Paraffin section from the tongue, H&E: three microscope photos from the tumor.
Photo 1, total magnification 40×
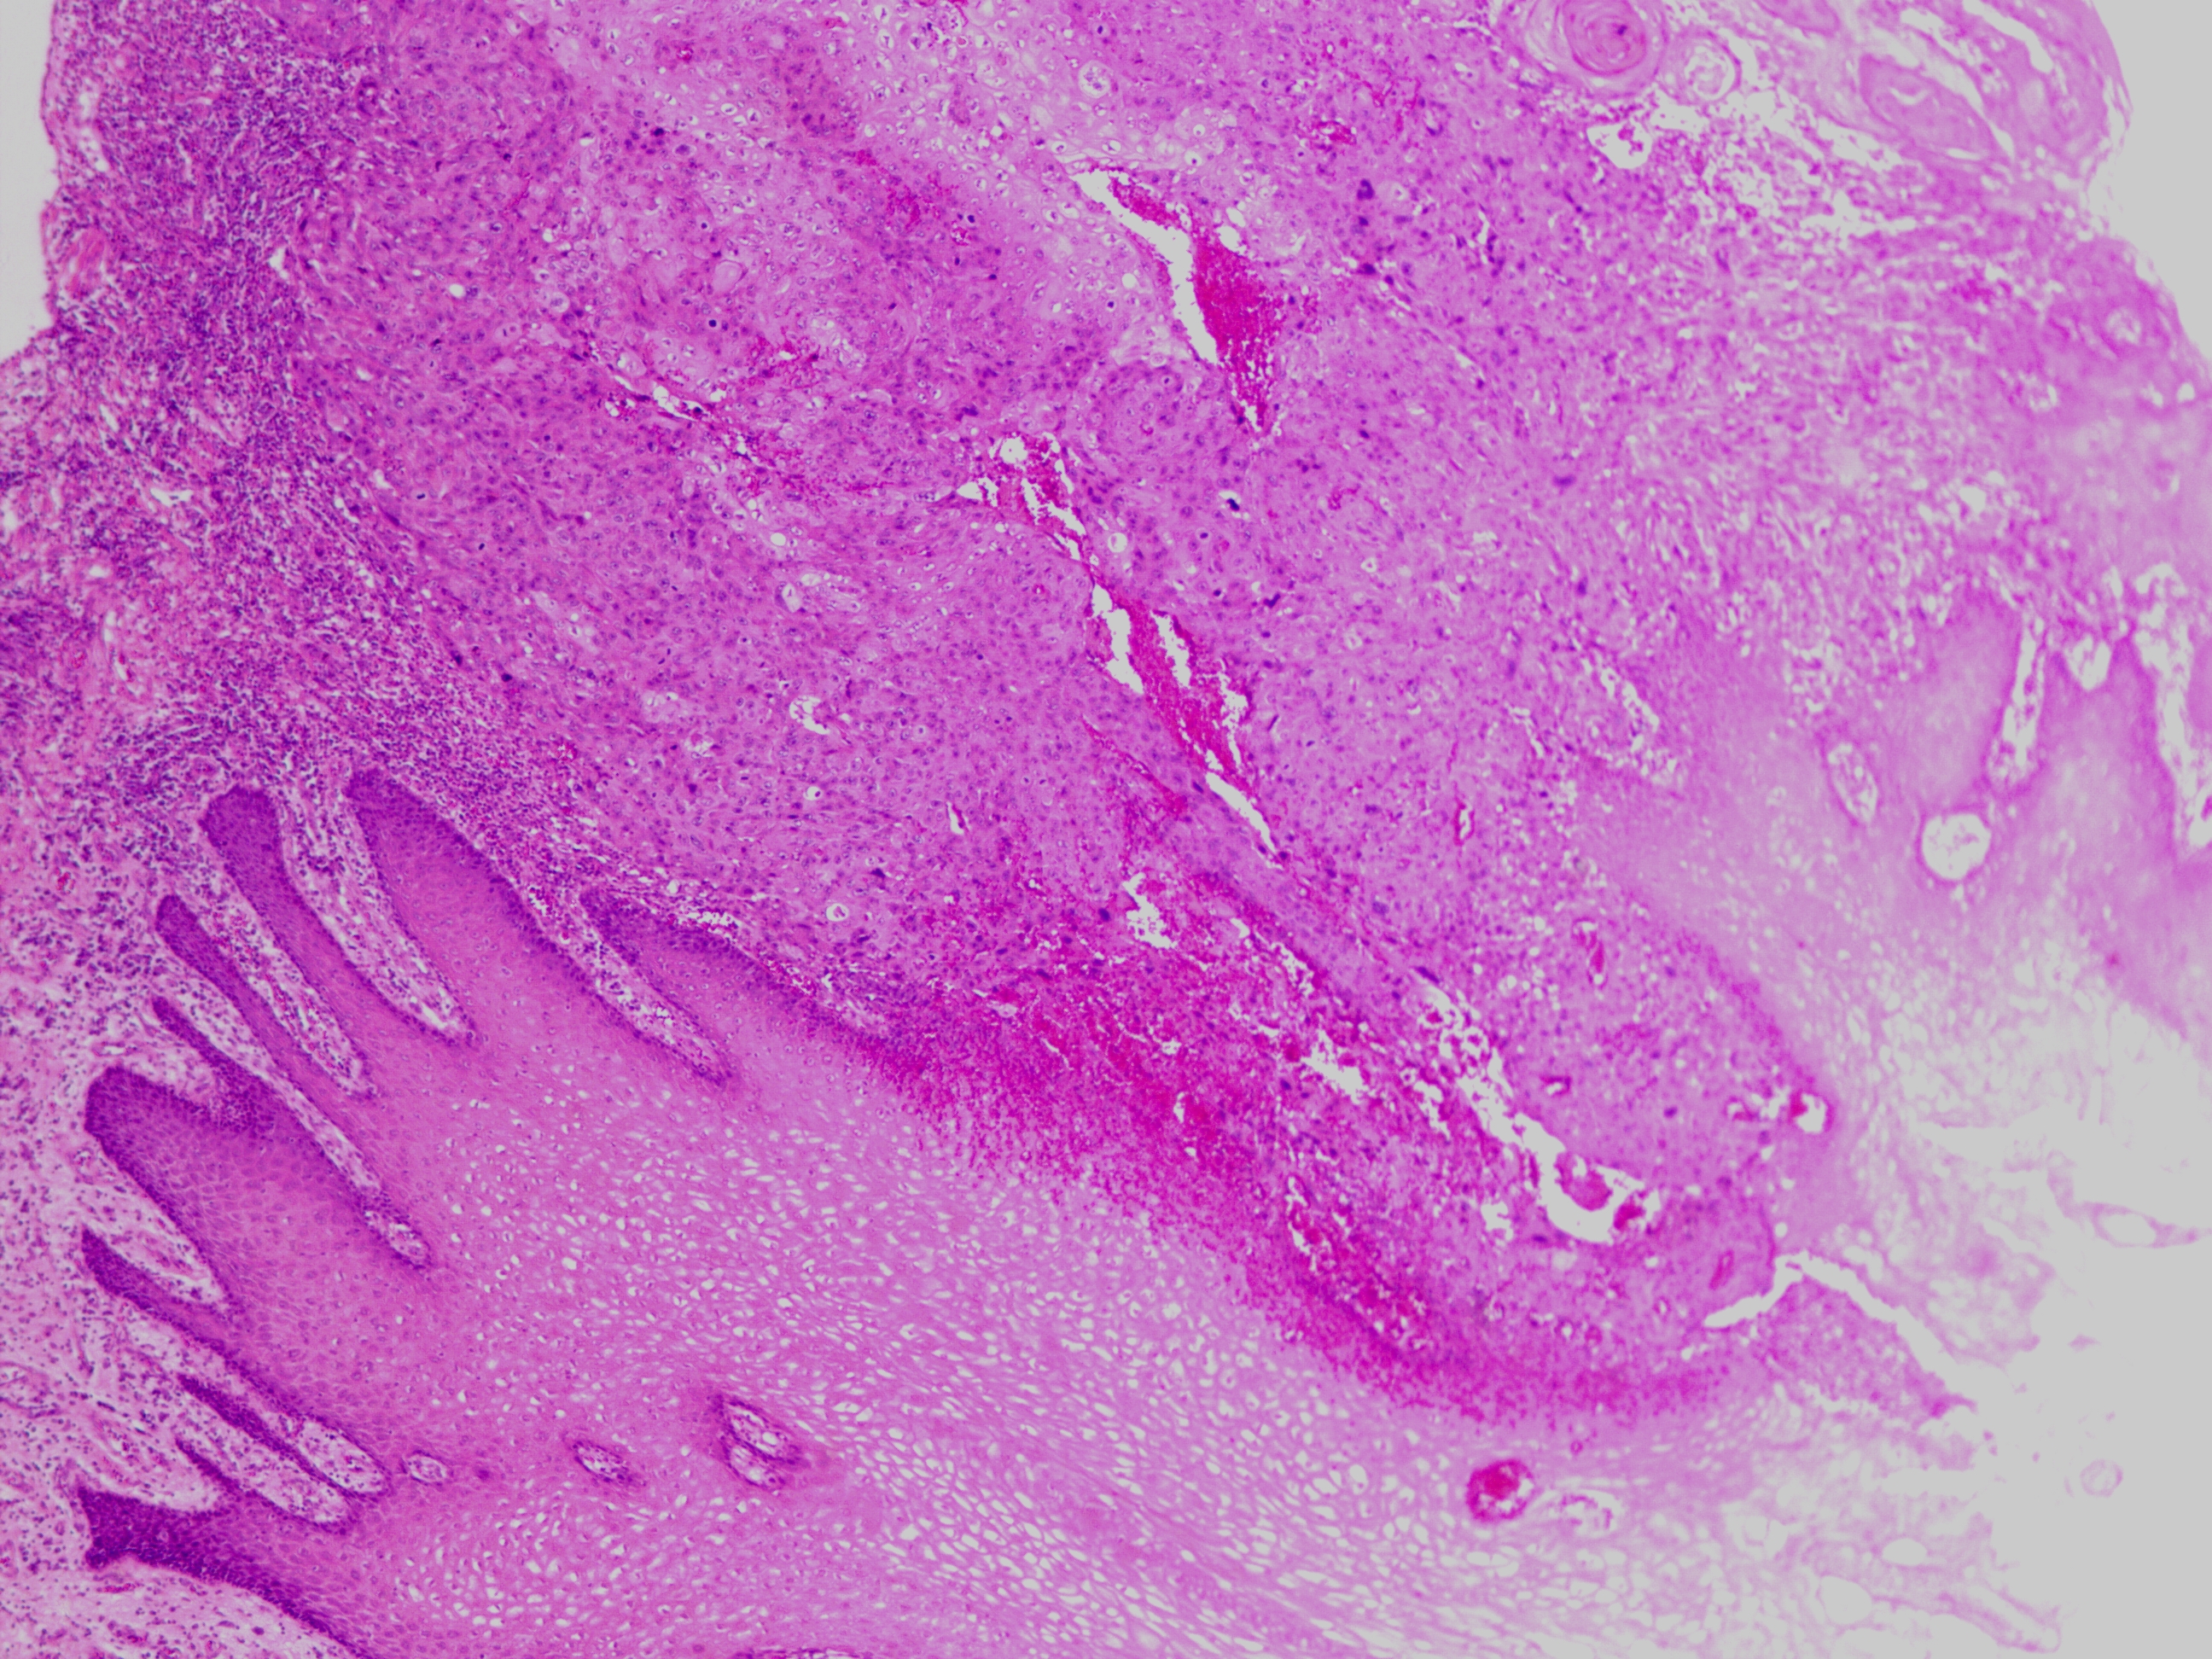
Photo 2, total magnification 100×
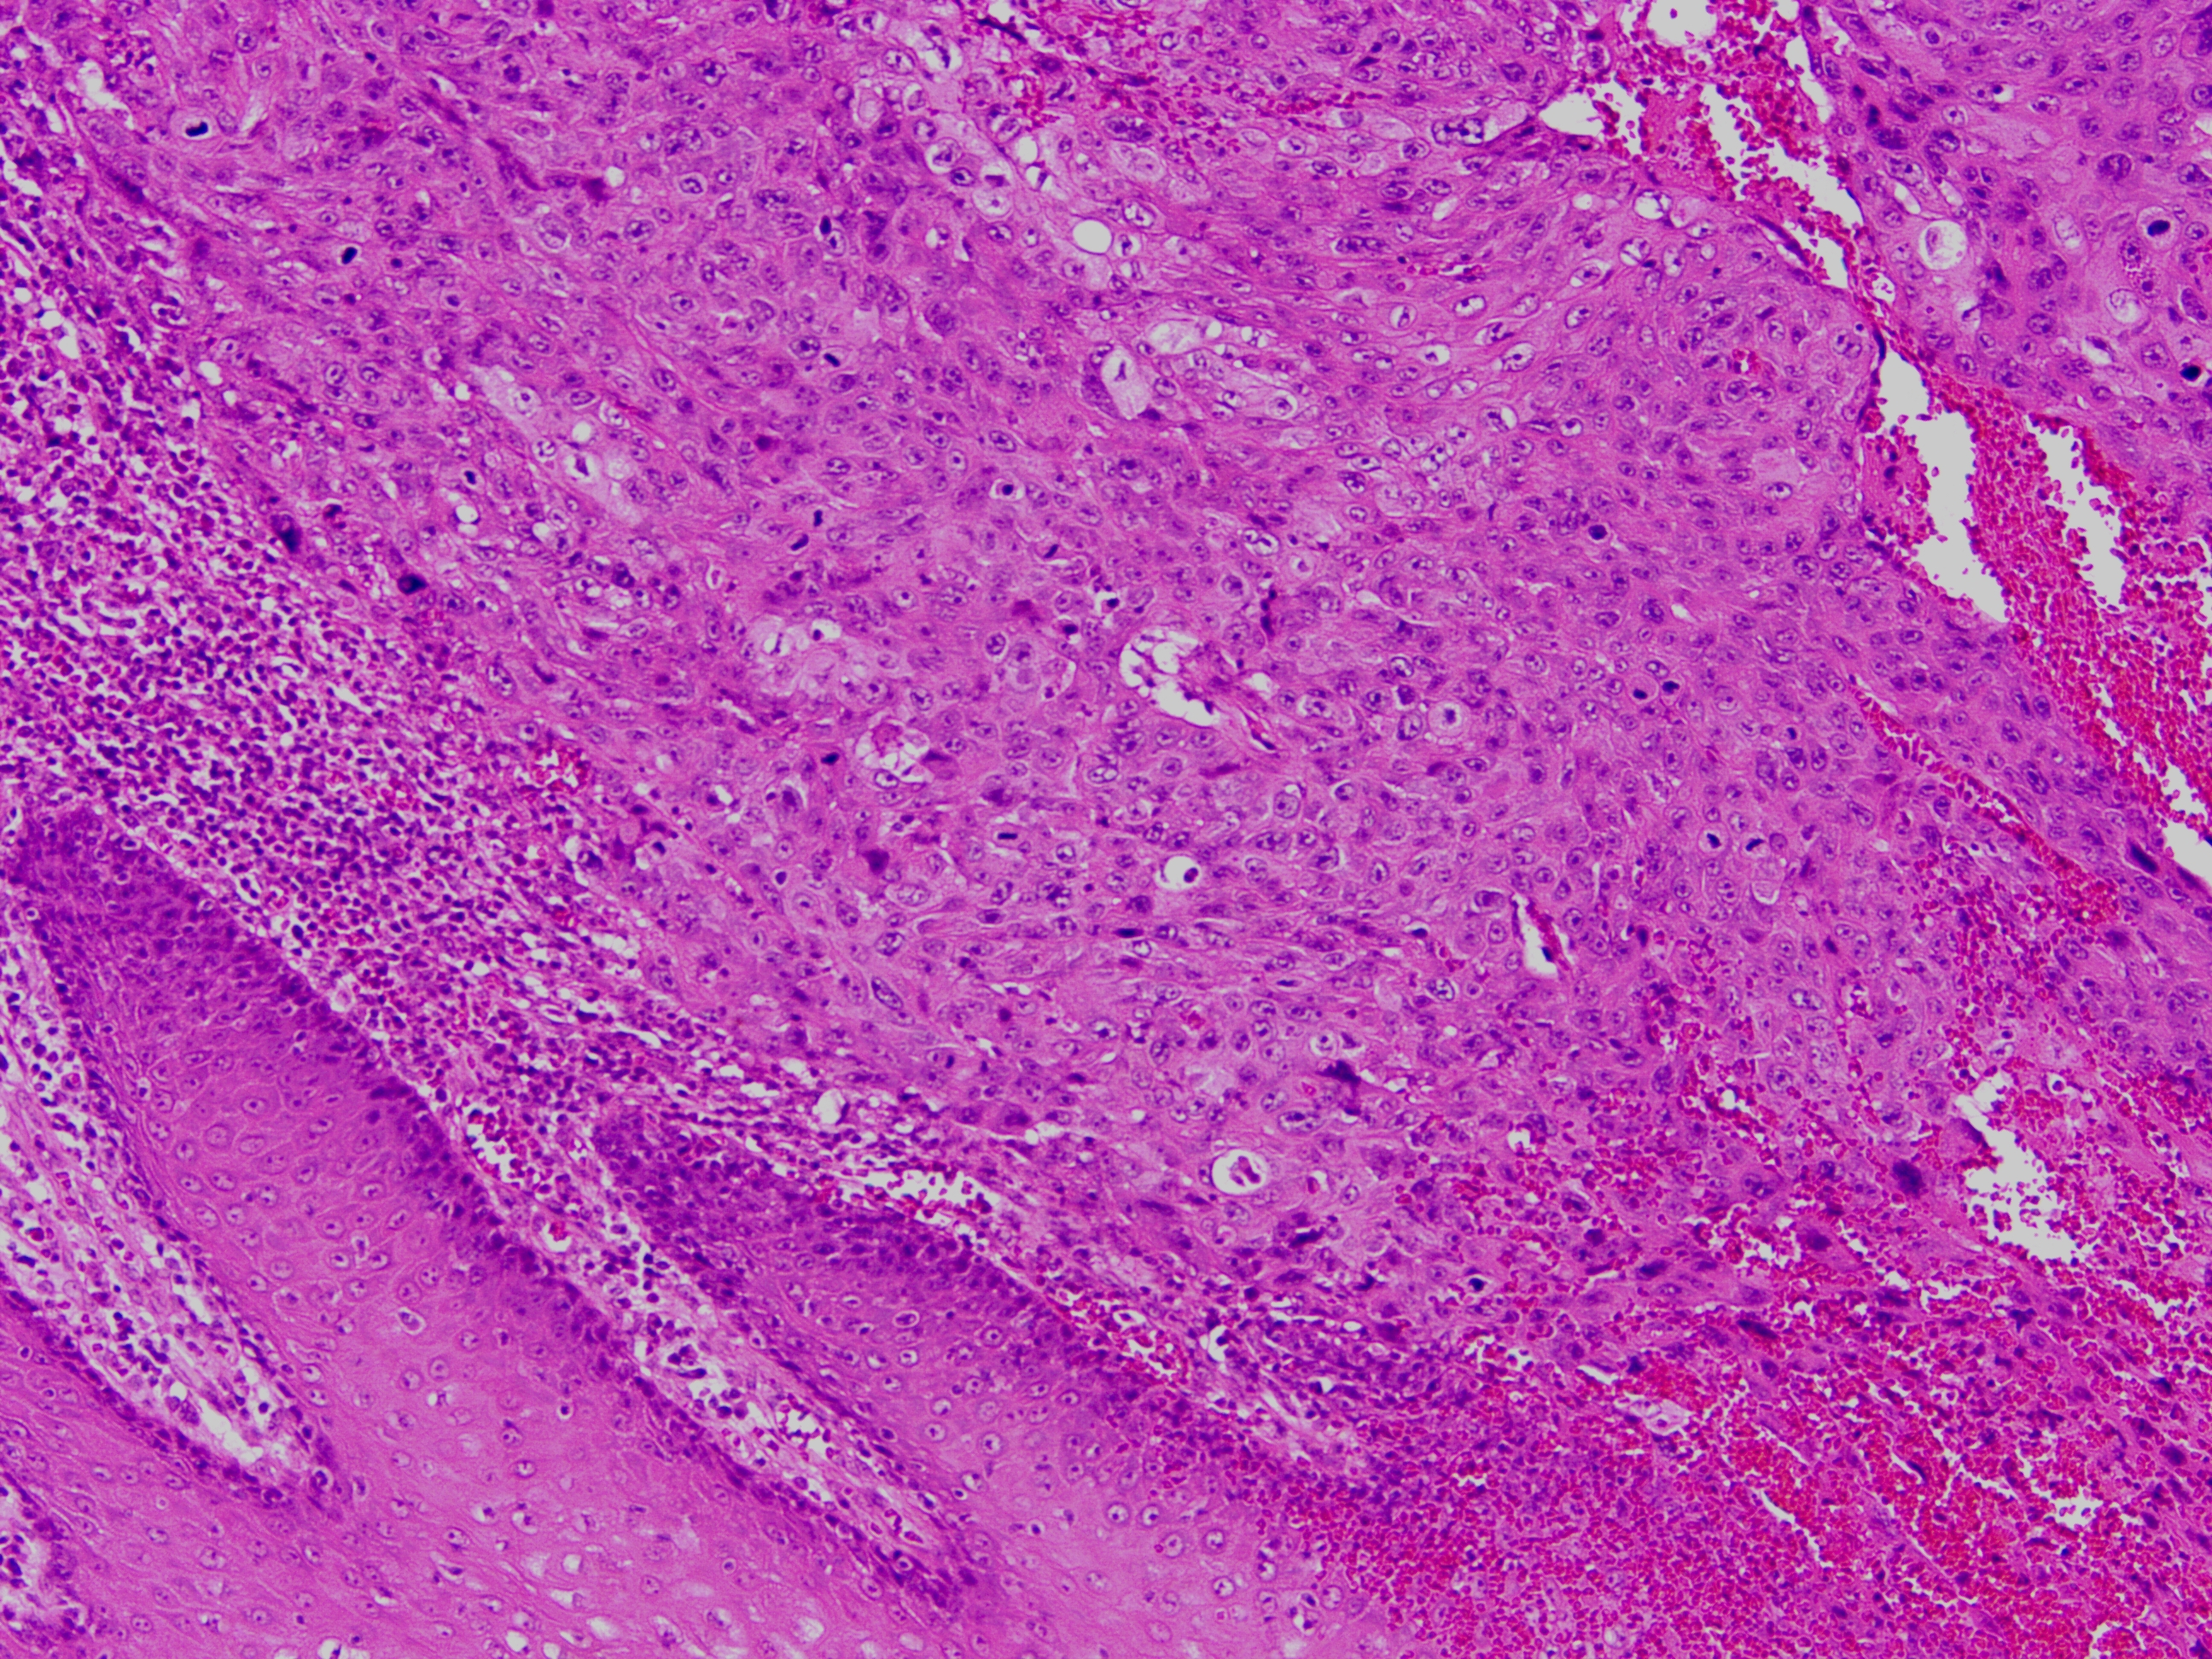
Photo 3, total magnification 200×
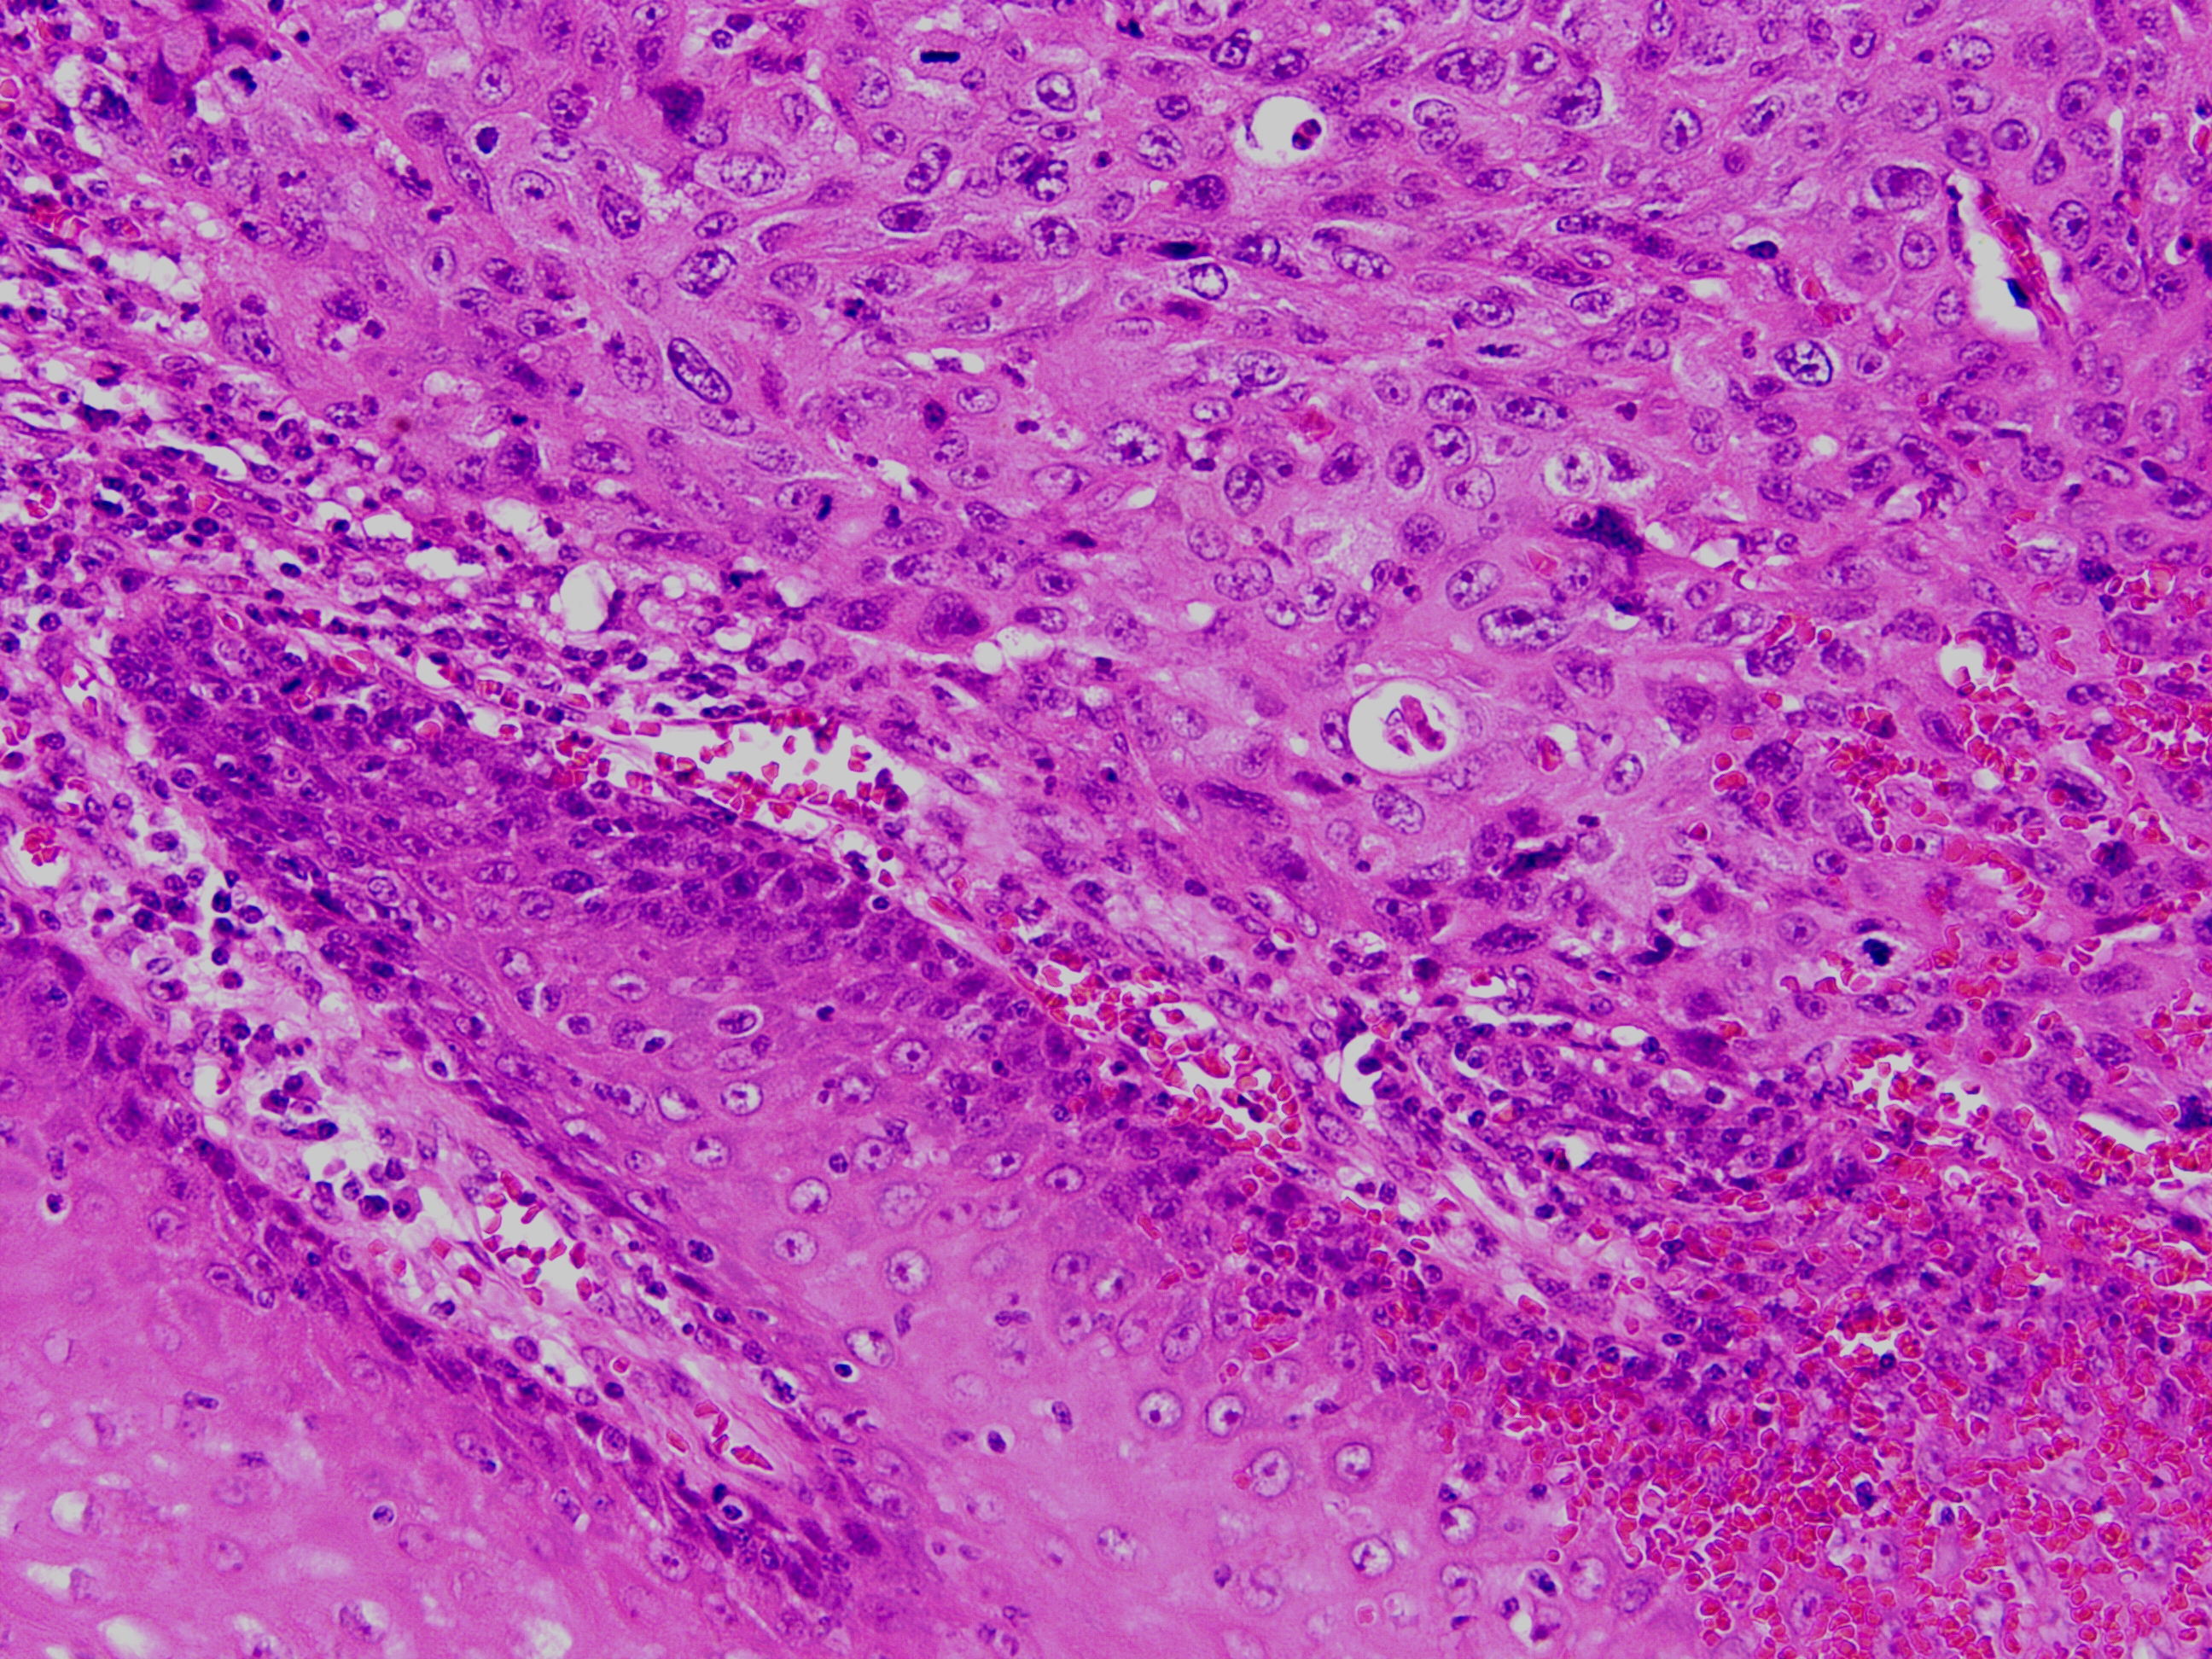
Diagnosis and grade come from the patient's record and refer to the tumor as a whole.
The patient's tumor was reported as moderately differentiated squamous cell carcinoma of the tongue.